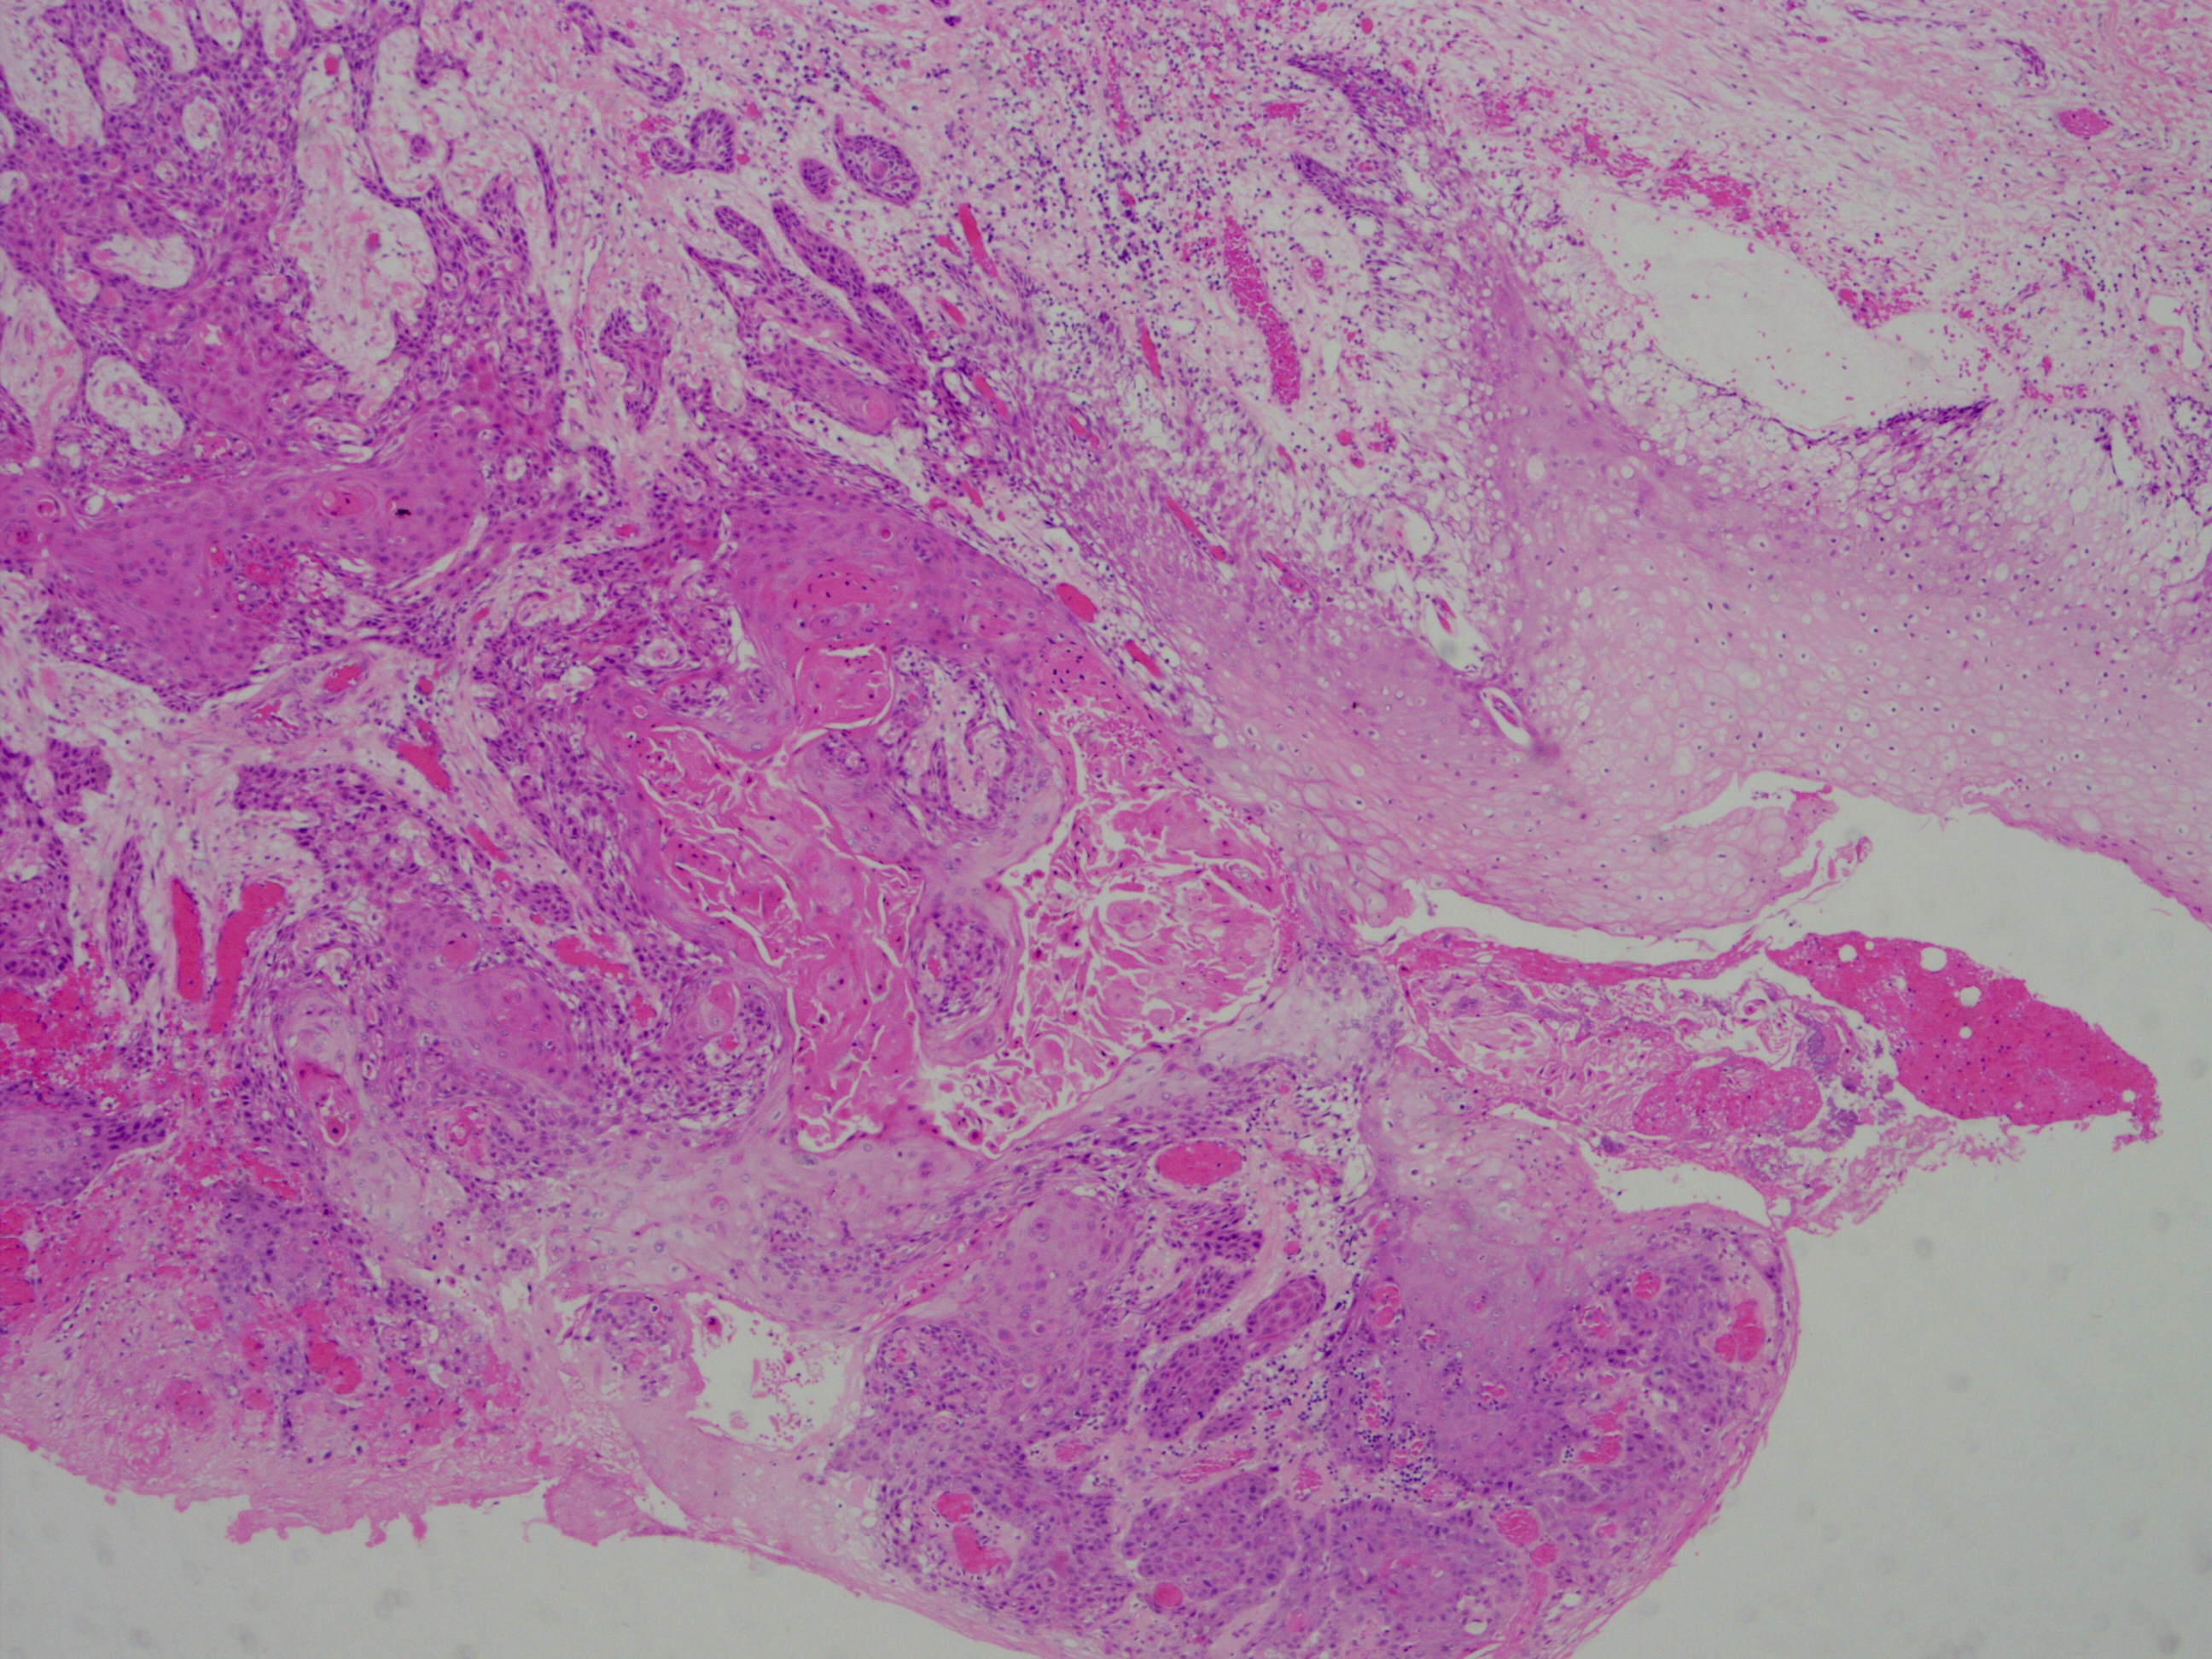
(H&E, original magnification ×40)
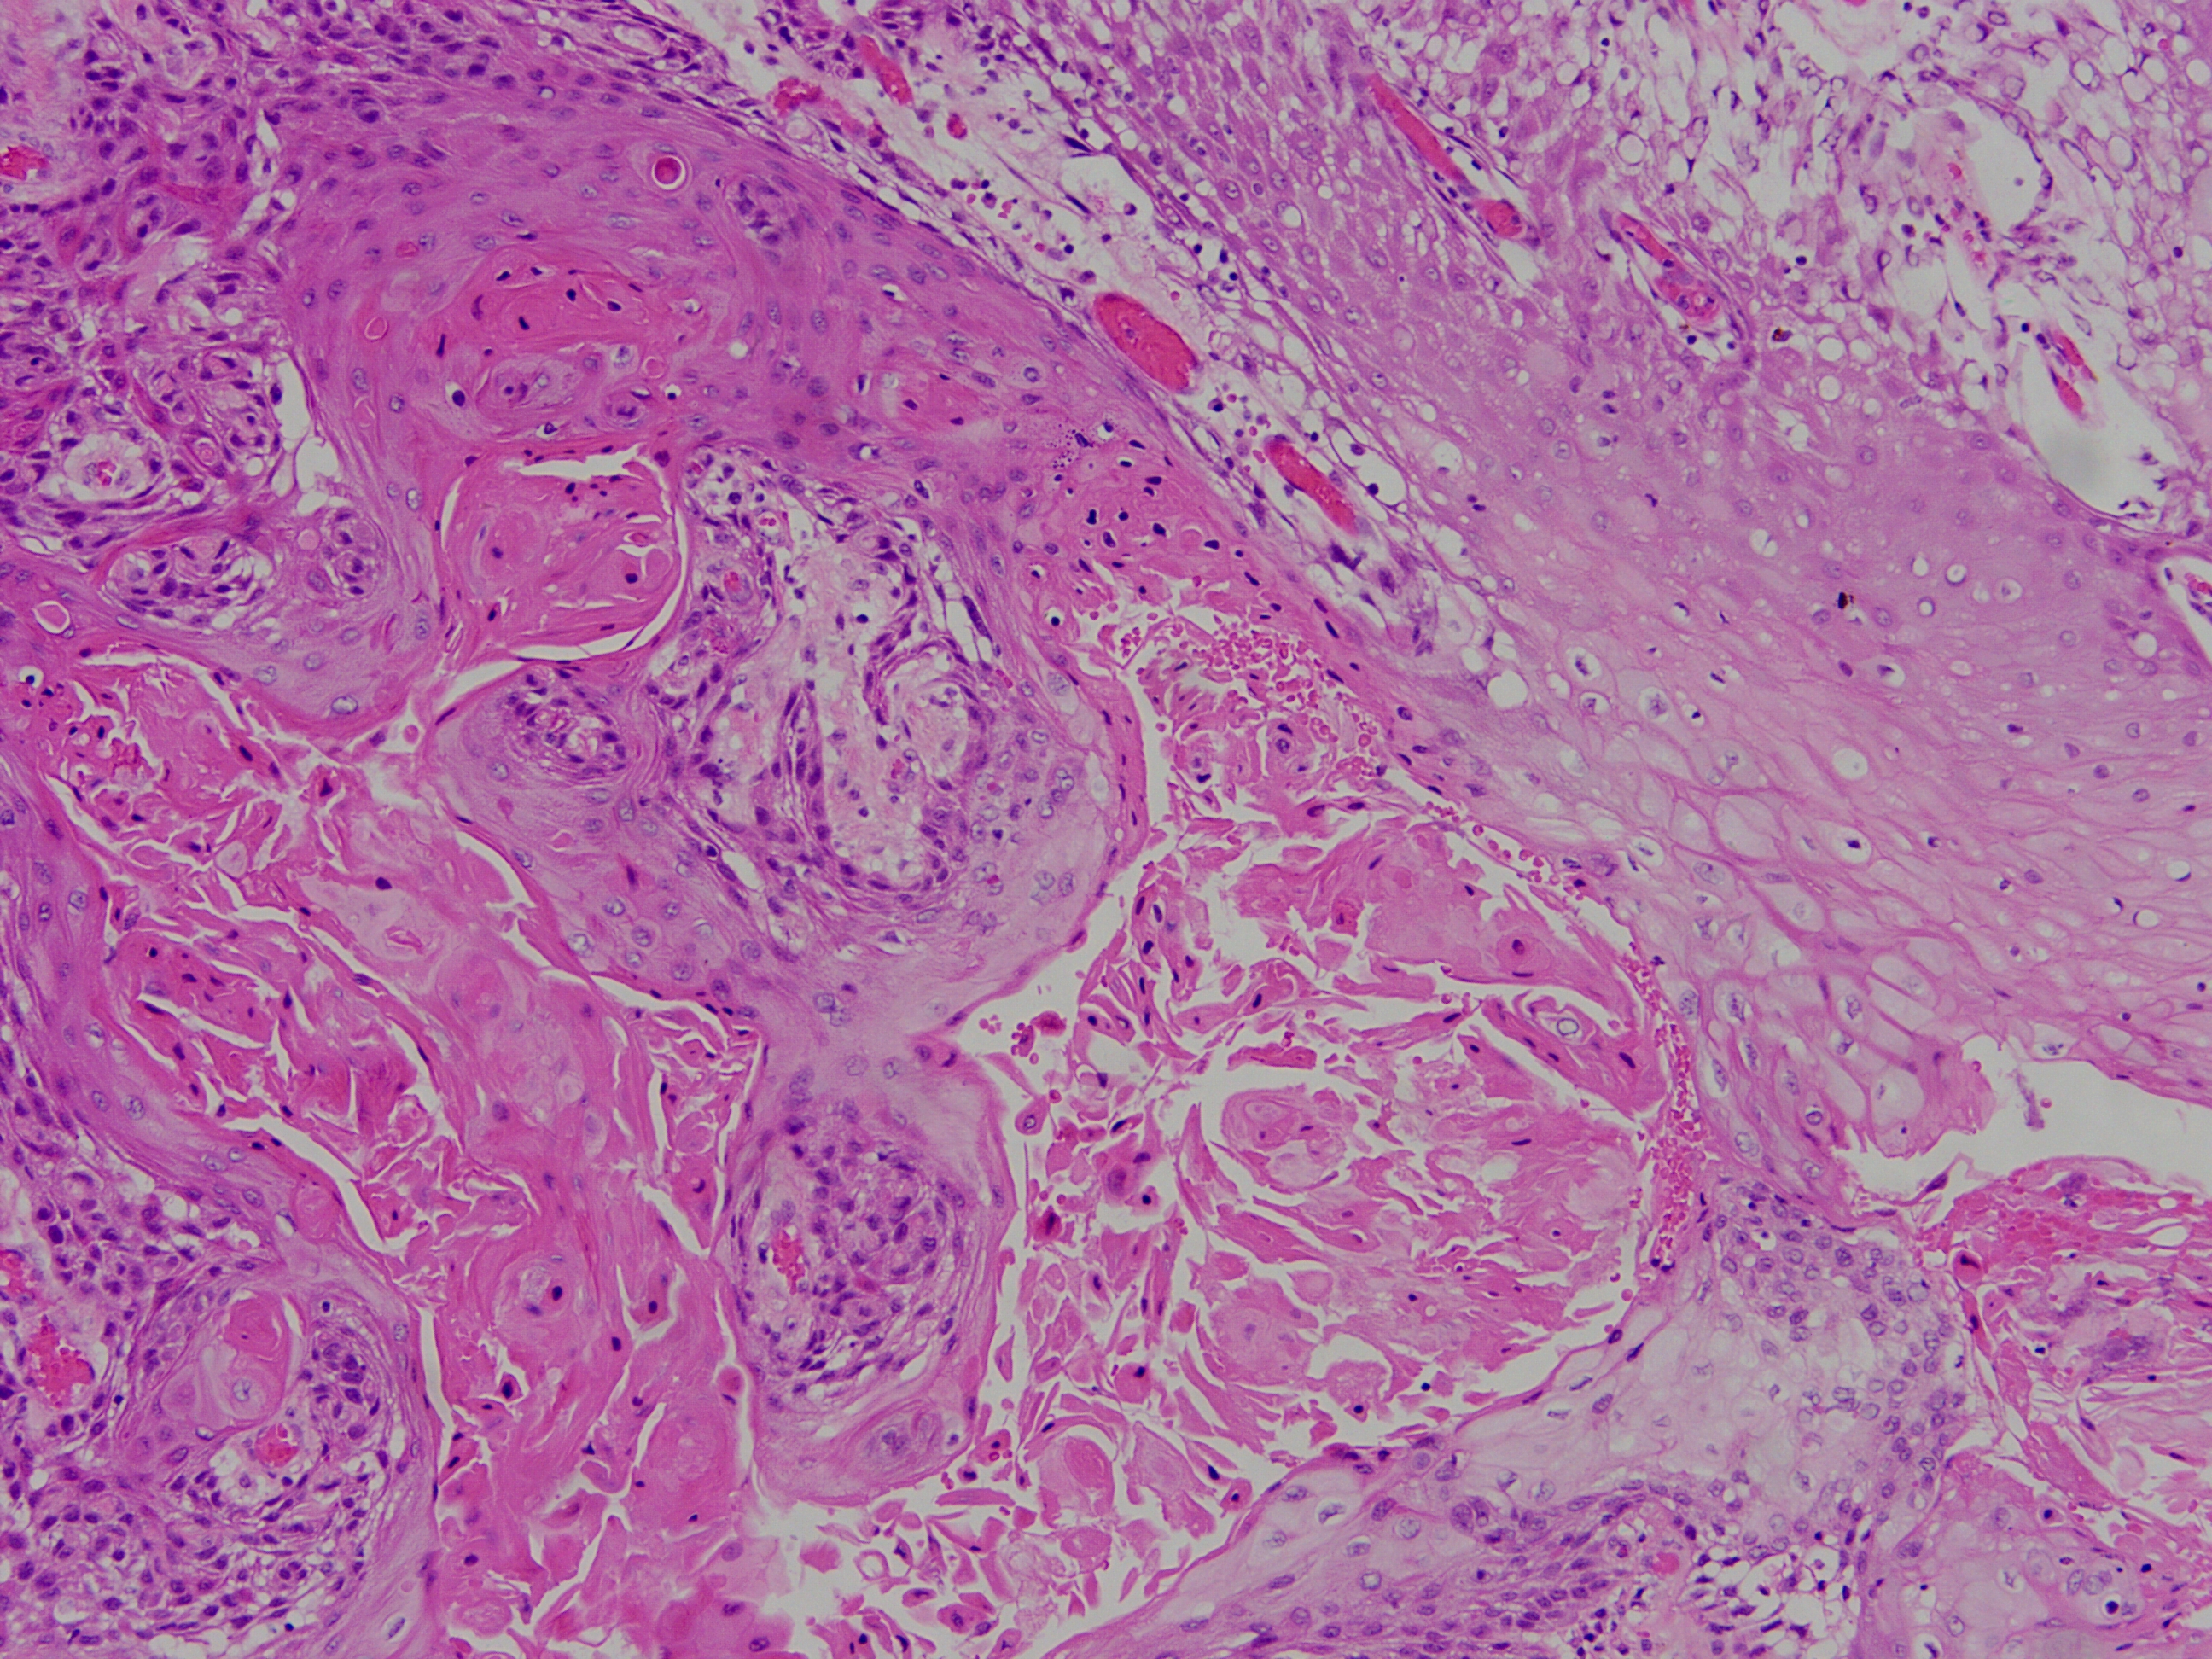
(H&E, original magnification ×100)
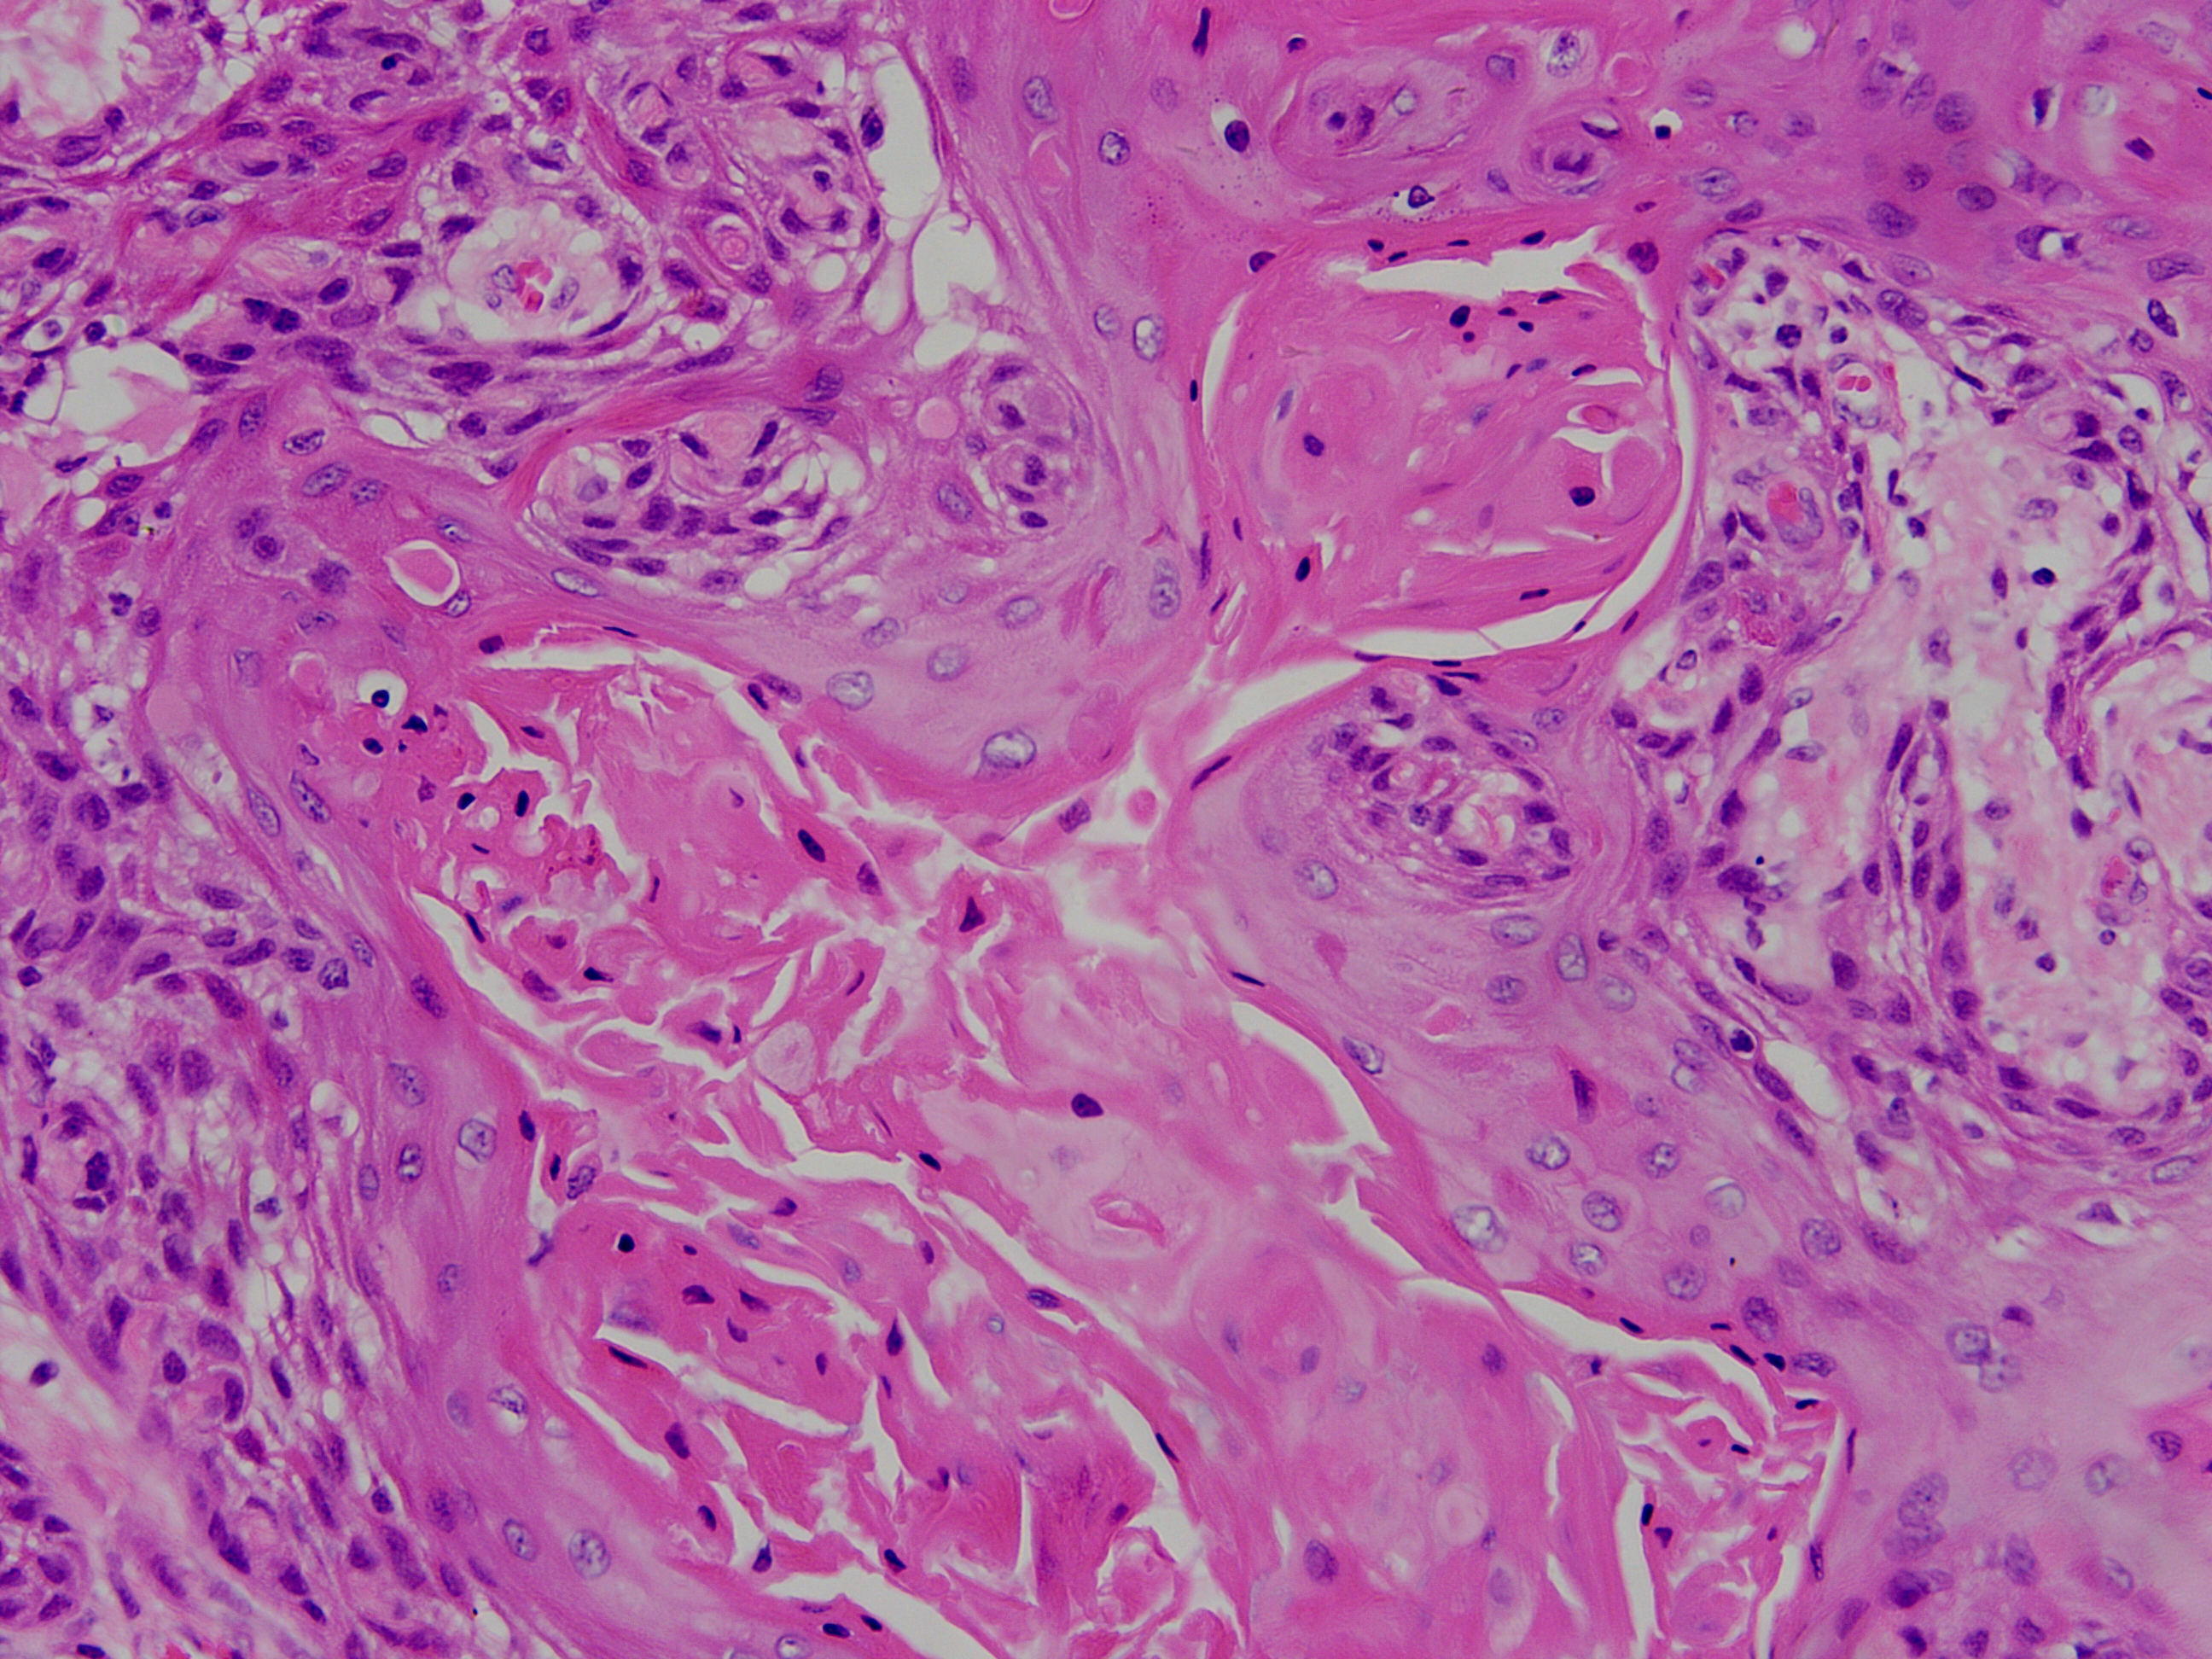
(H&E, original magnification ×200)
Light microscopy, hematoxylin and eosin stain, tissue from the gingiva or jaw. In view is the lesion.
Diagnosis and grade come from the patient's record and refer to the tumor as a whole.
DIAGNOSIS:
Moderately differentiated squamous cell carcinoma (G2).